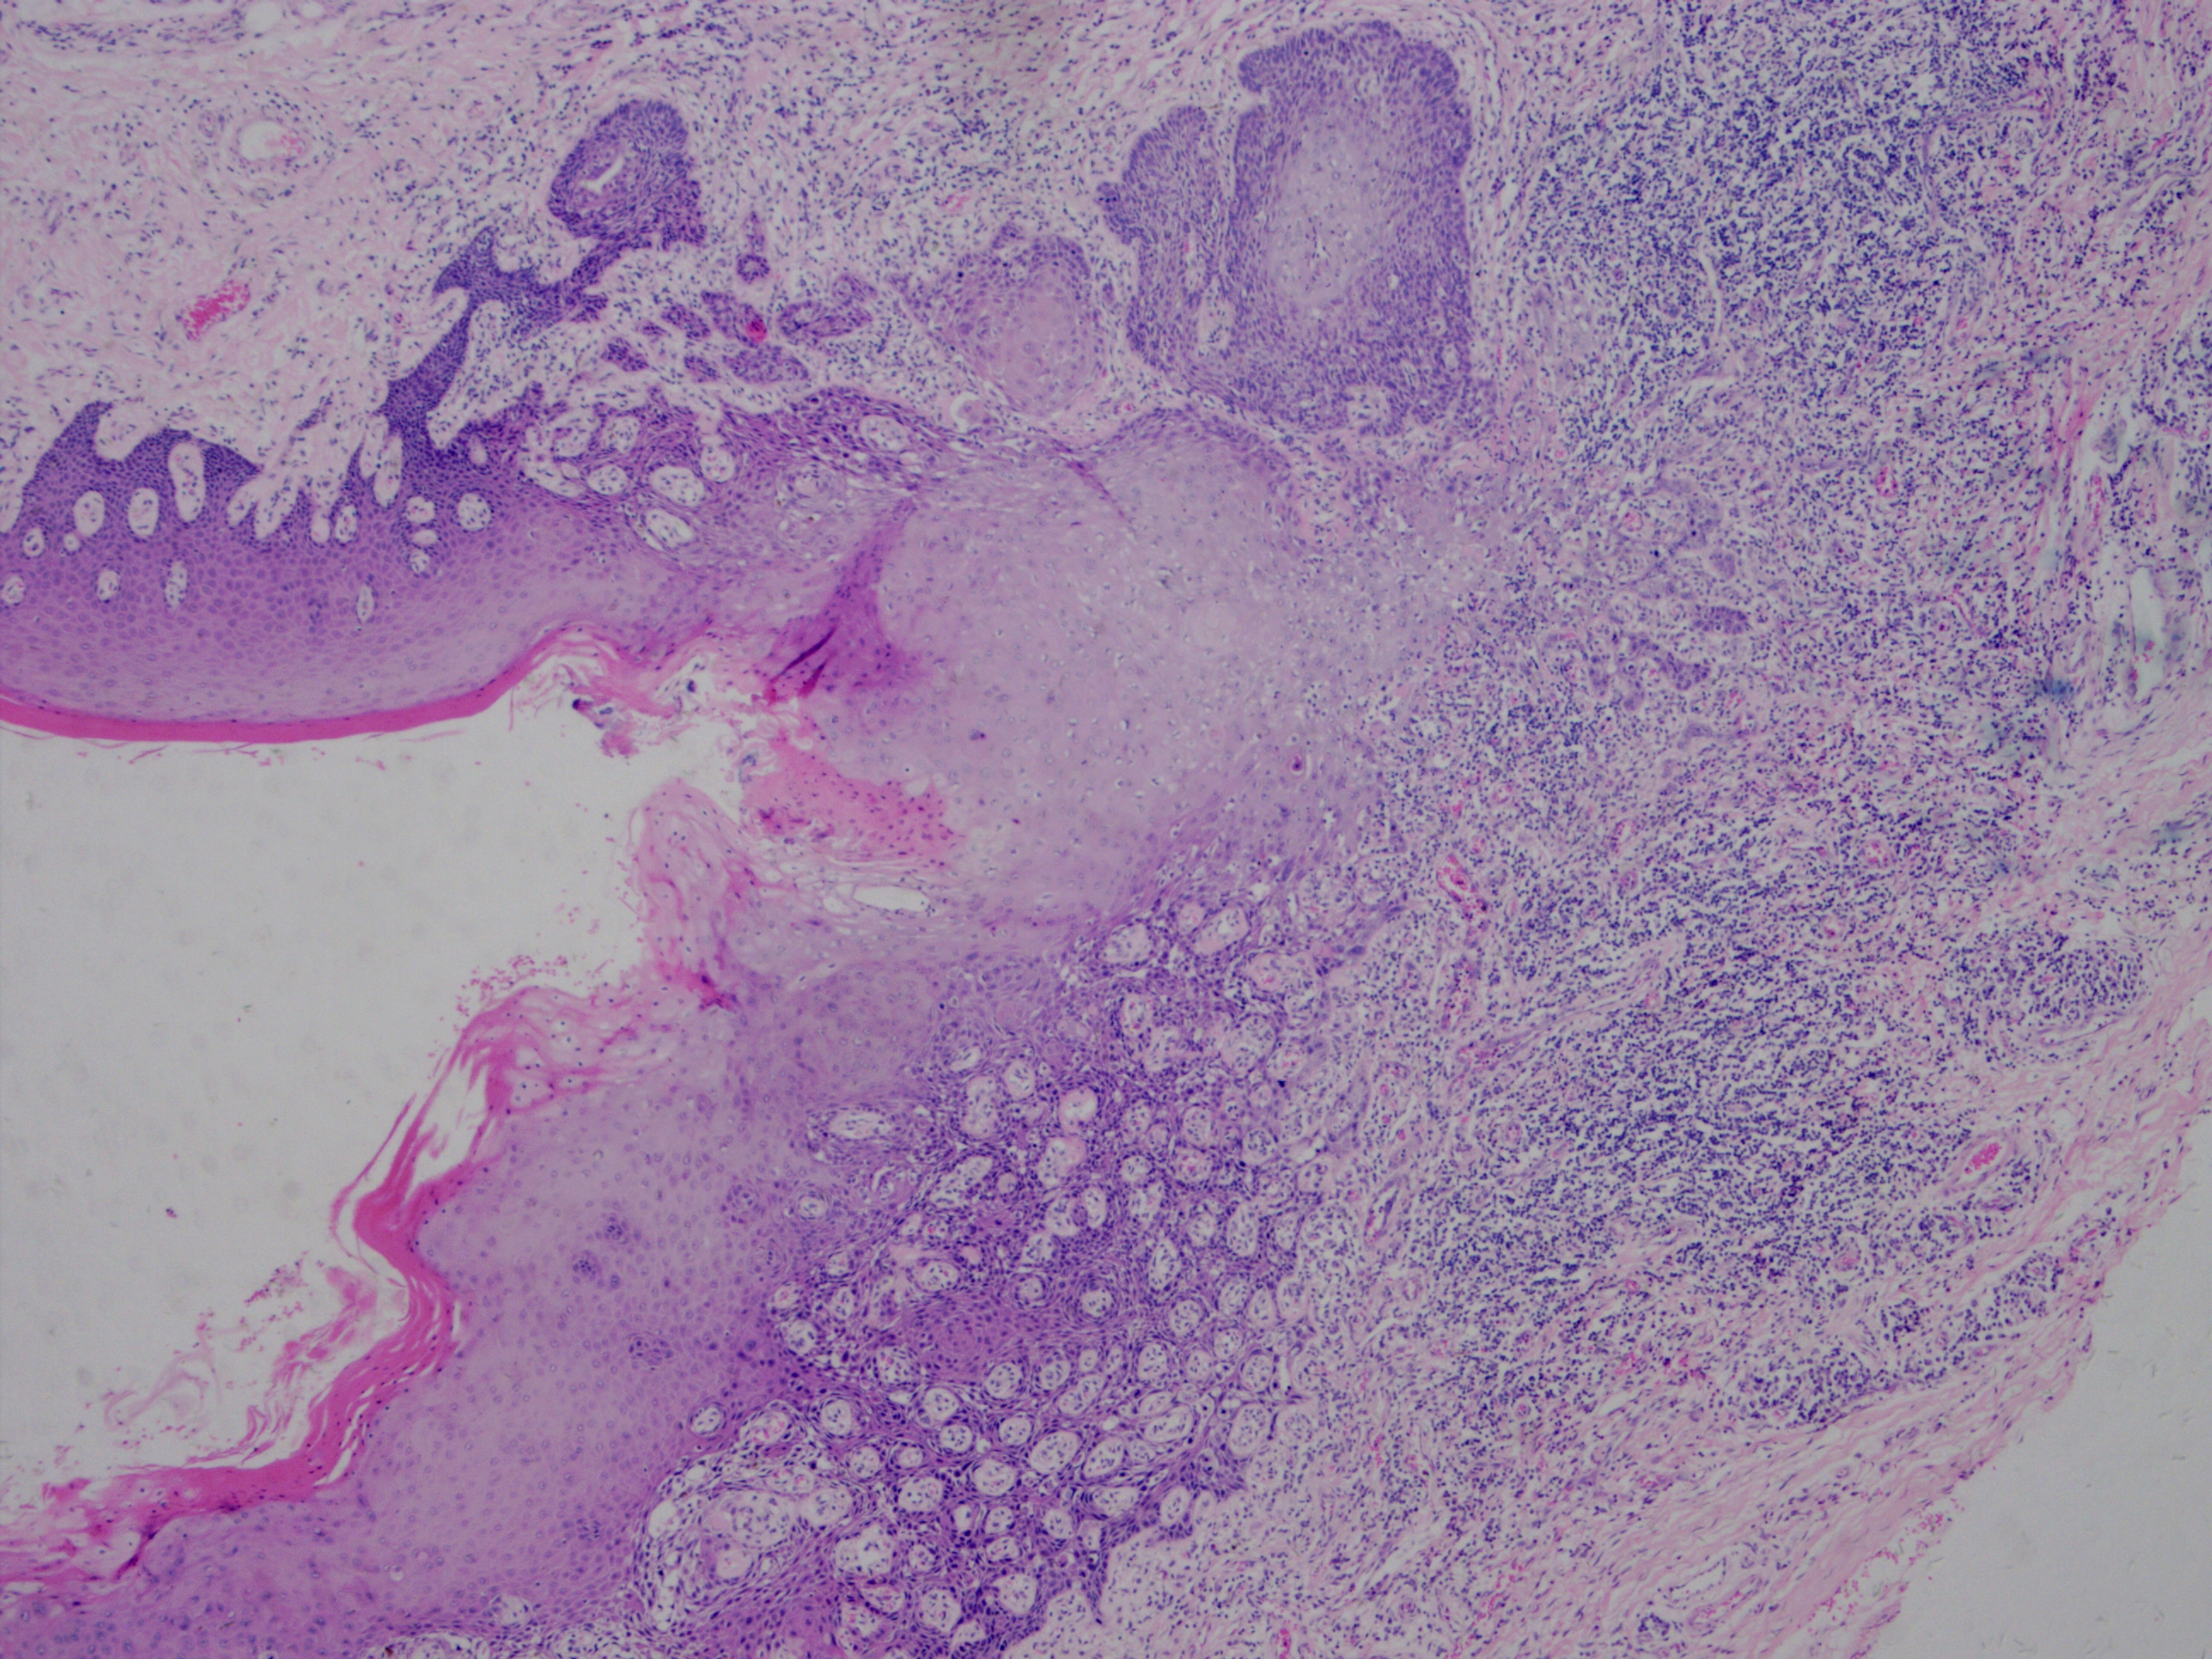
(H&E, ×40)
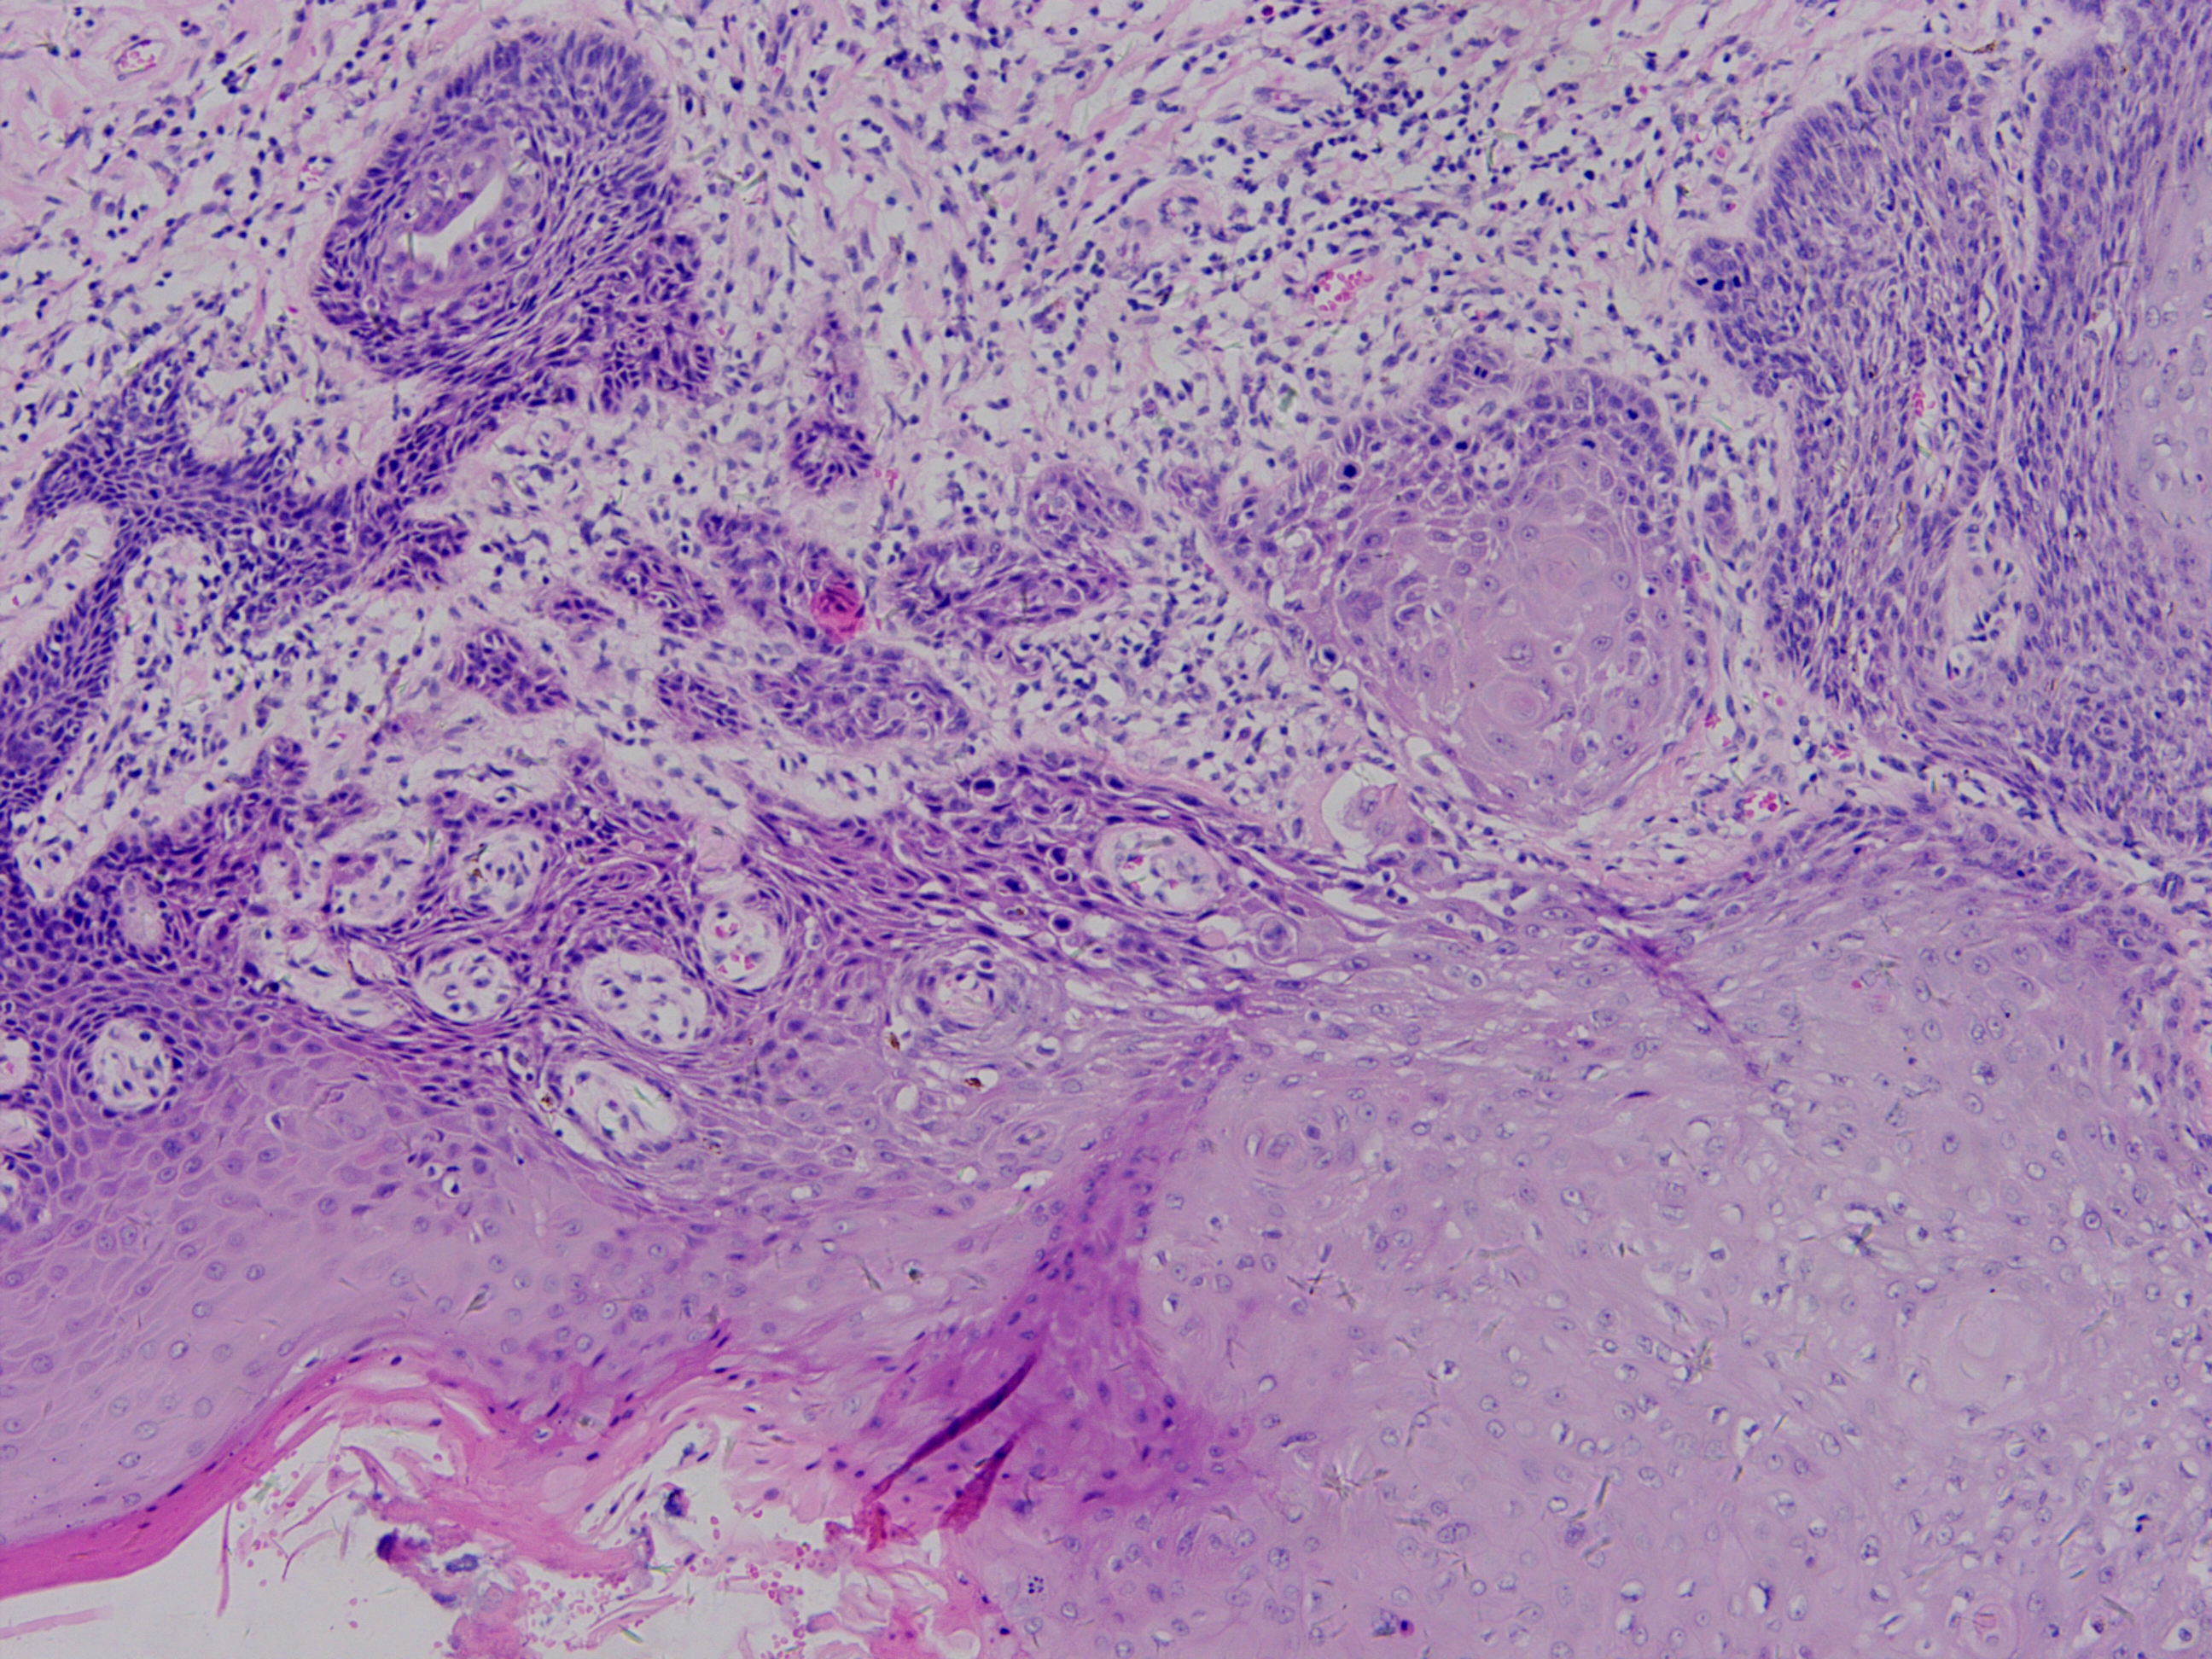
(H&E, ×100)
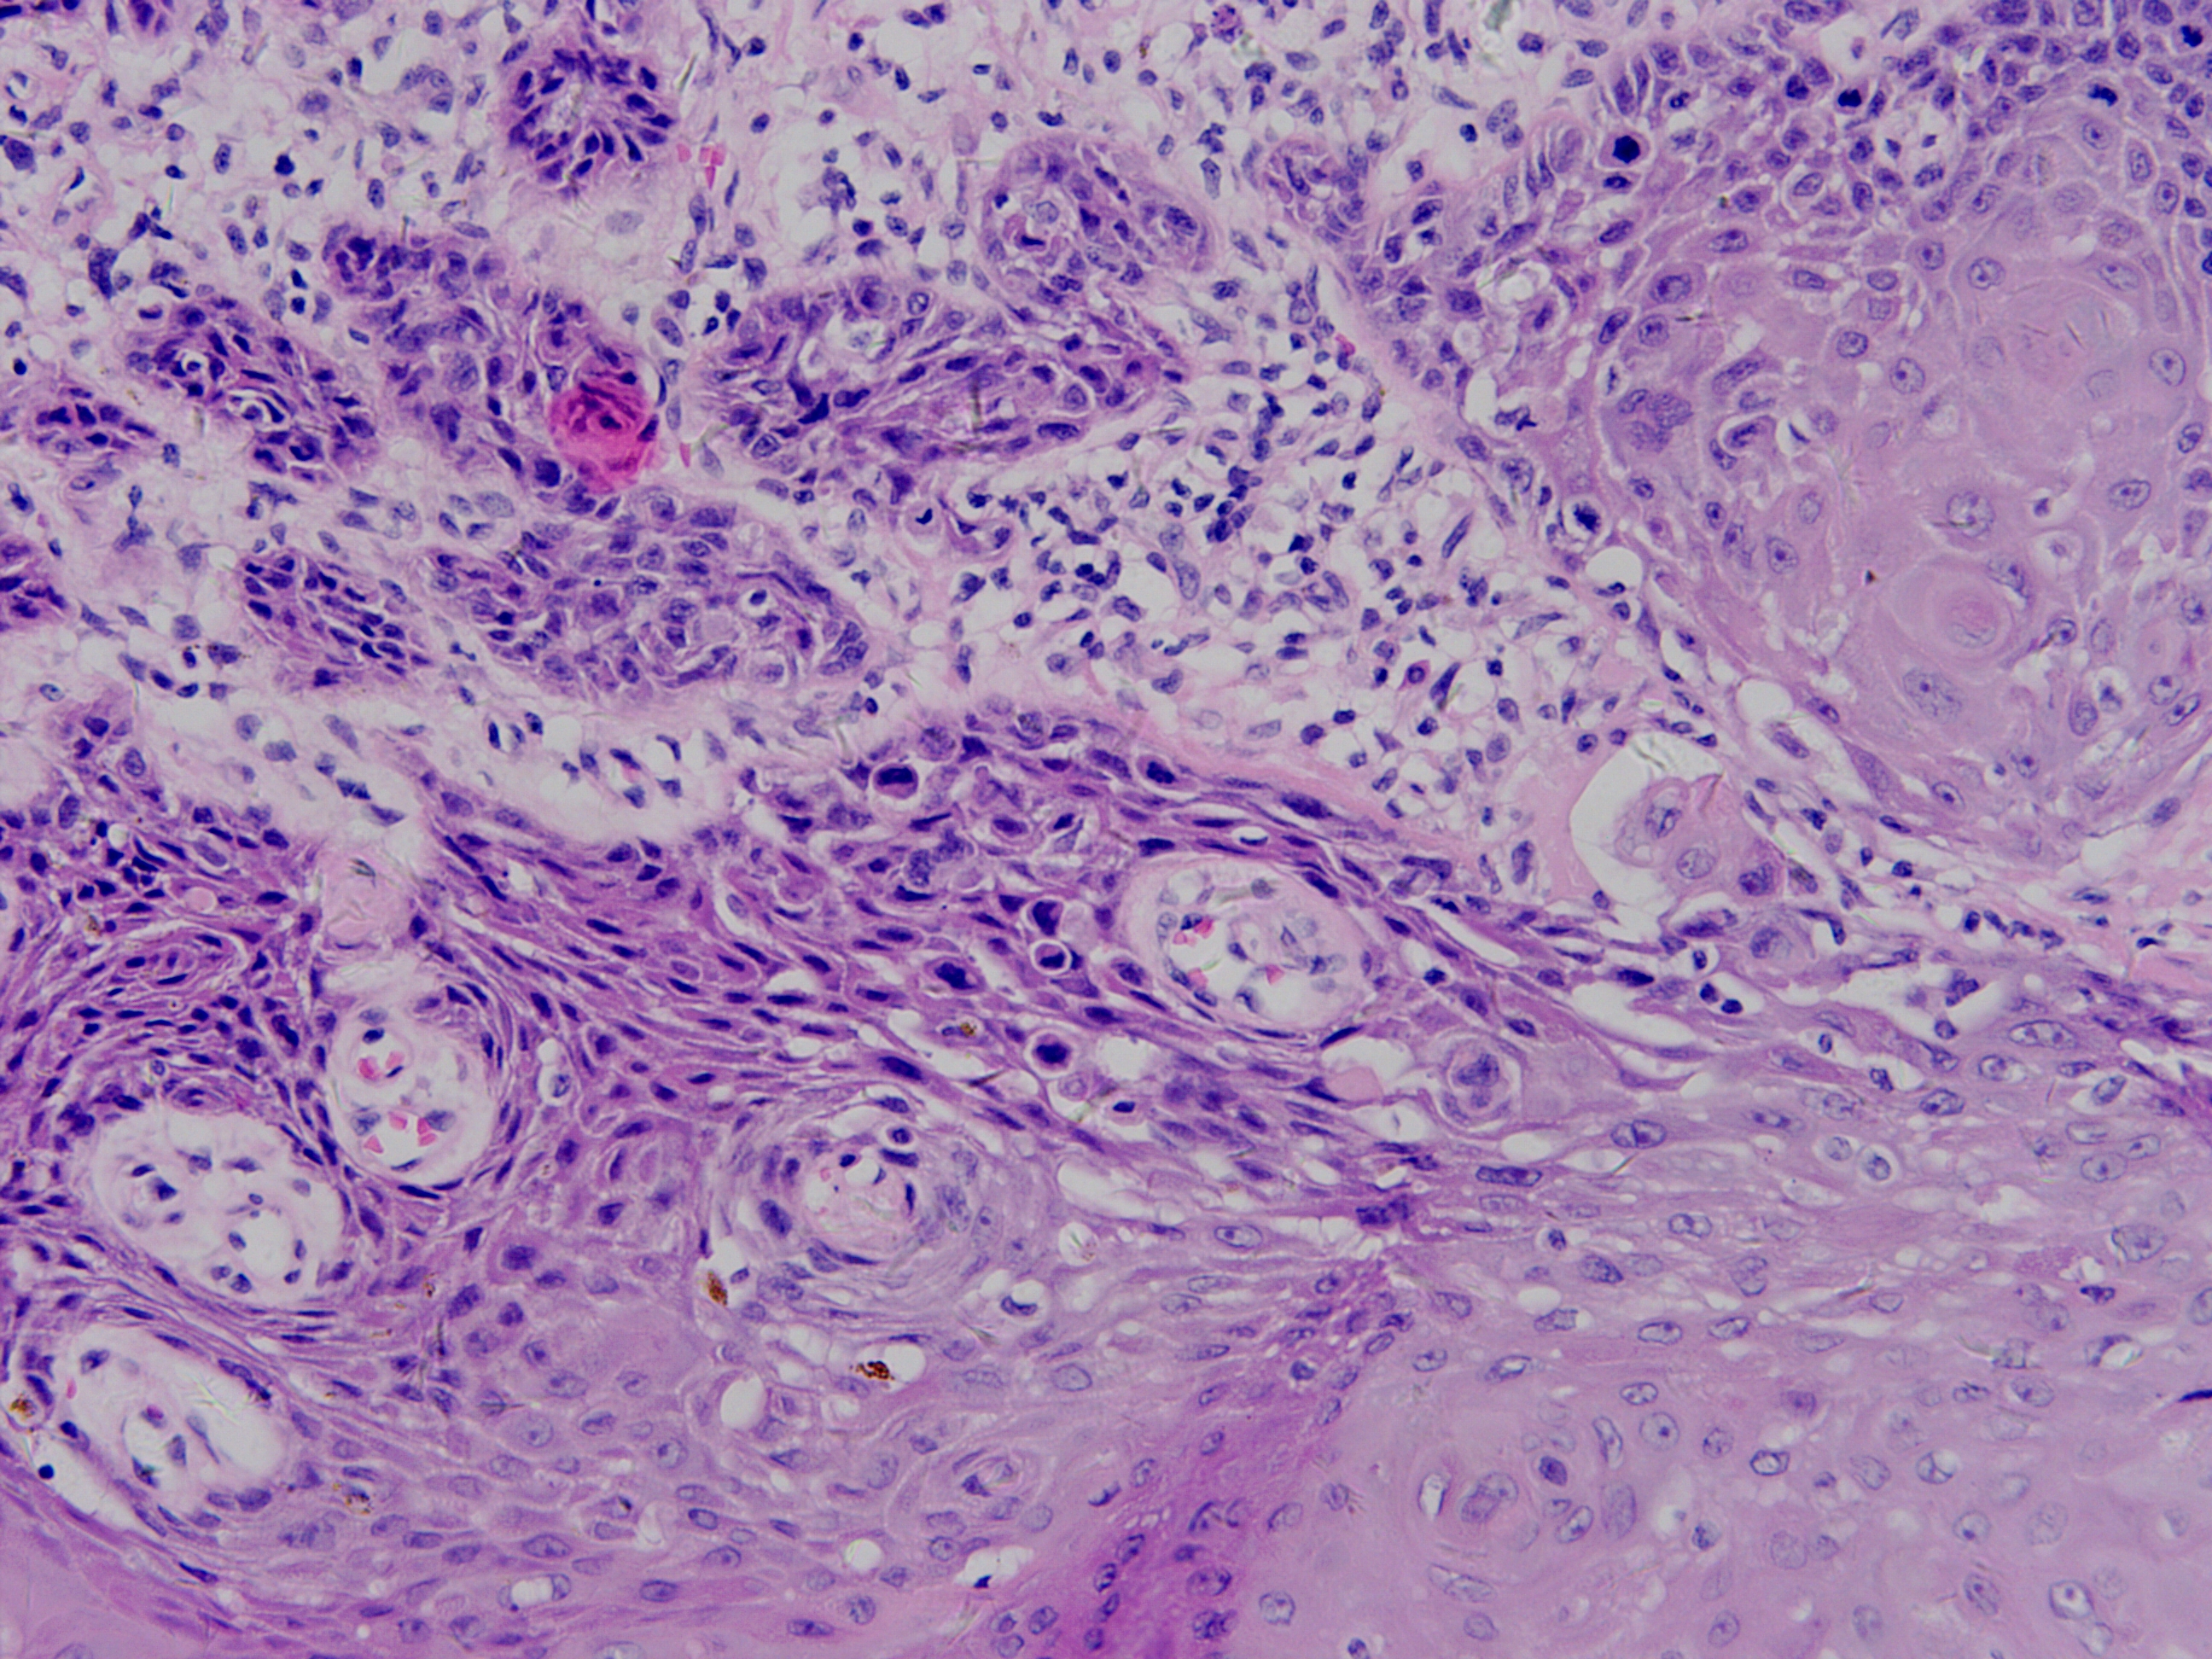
(H&E, ×200)
Hematoxylin and eosin section from the gingiva or jaw, with the tumor photographed through the microscope.
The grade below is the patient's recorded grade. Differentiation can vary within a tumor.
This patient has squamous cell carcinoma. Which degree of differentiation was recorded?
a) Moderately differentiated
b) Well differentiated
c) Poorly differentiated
Answer: a) Moderately differentiated.